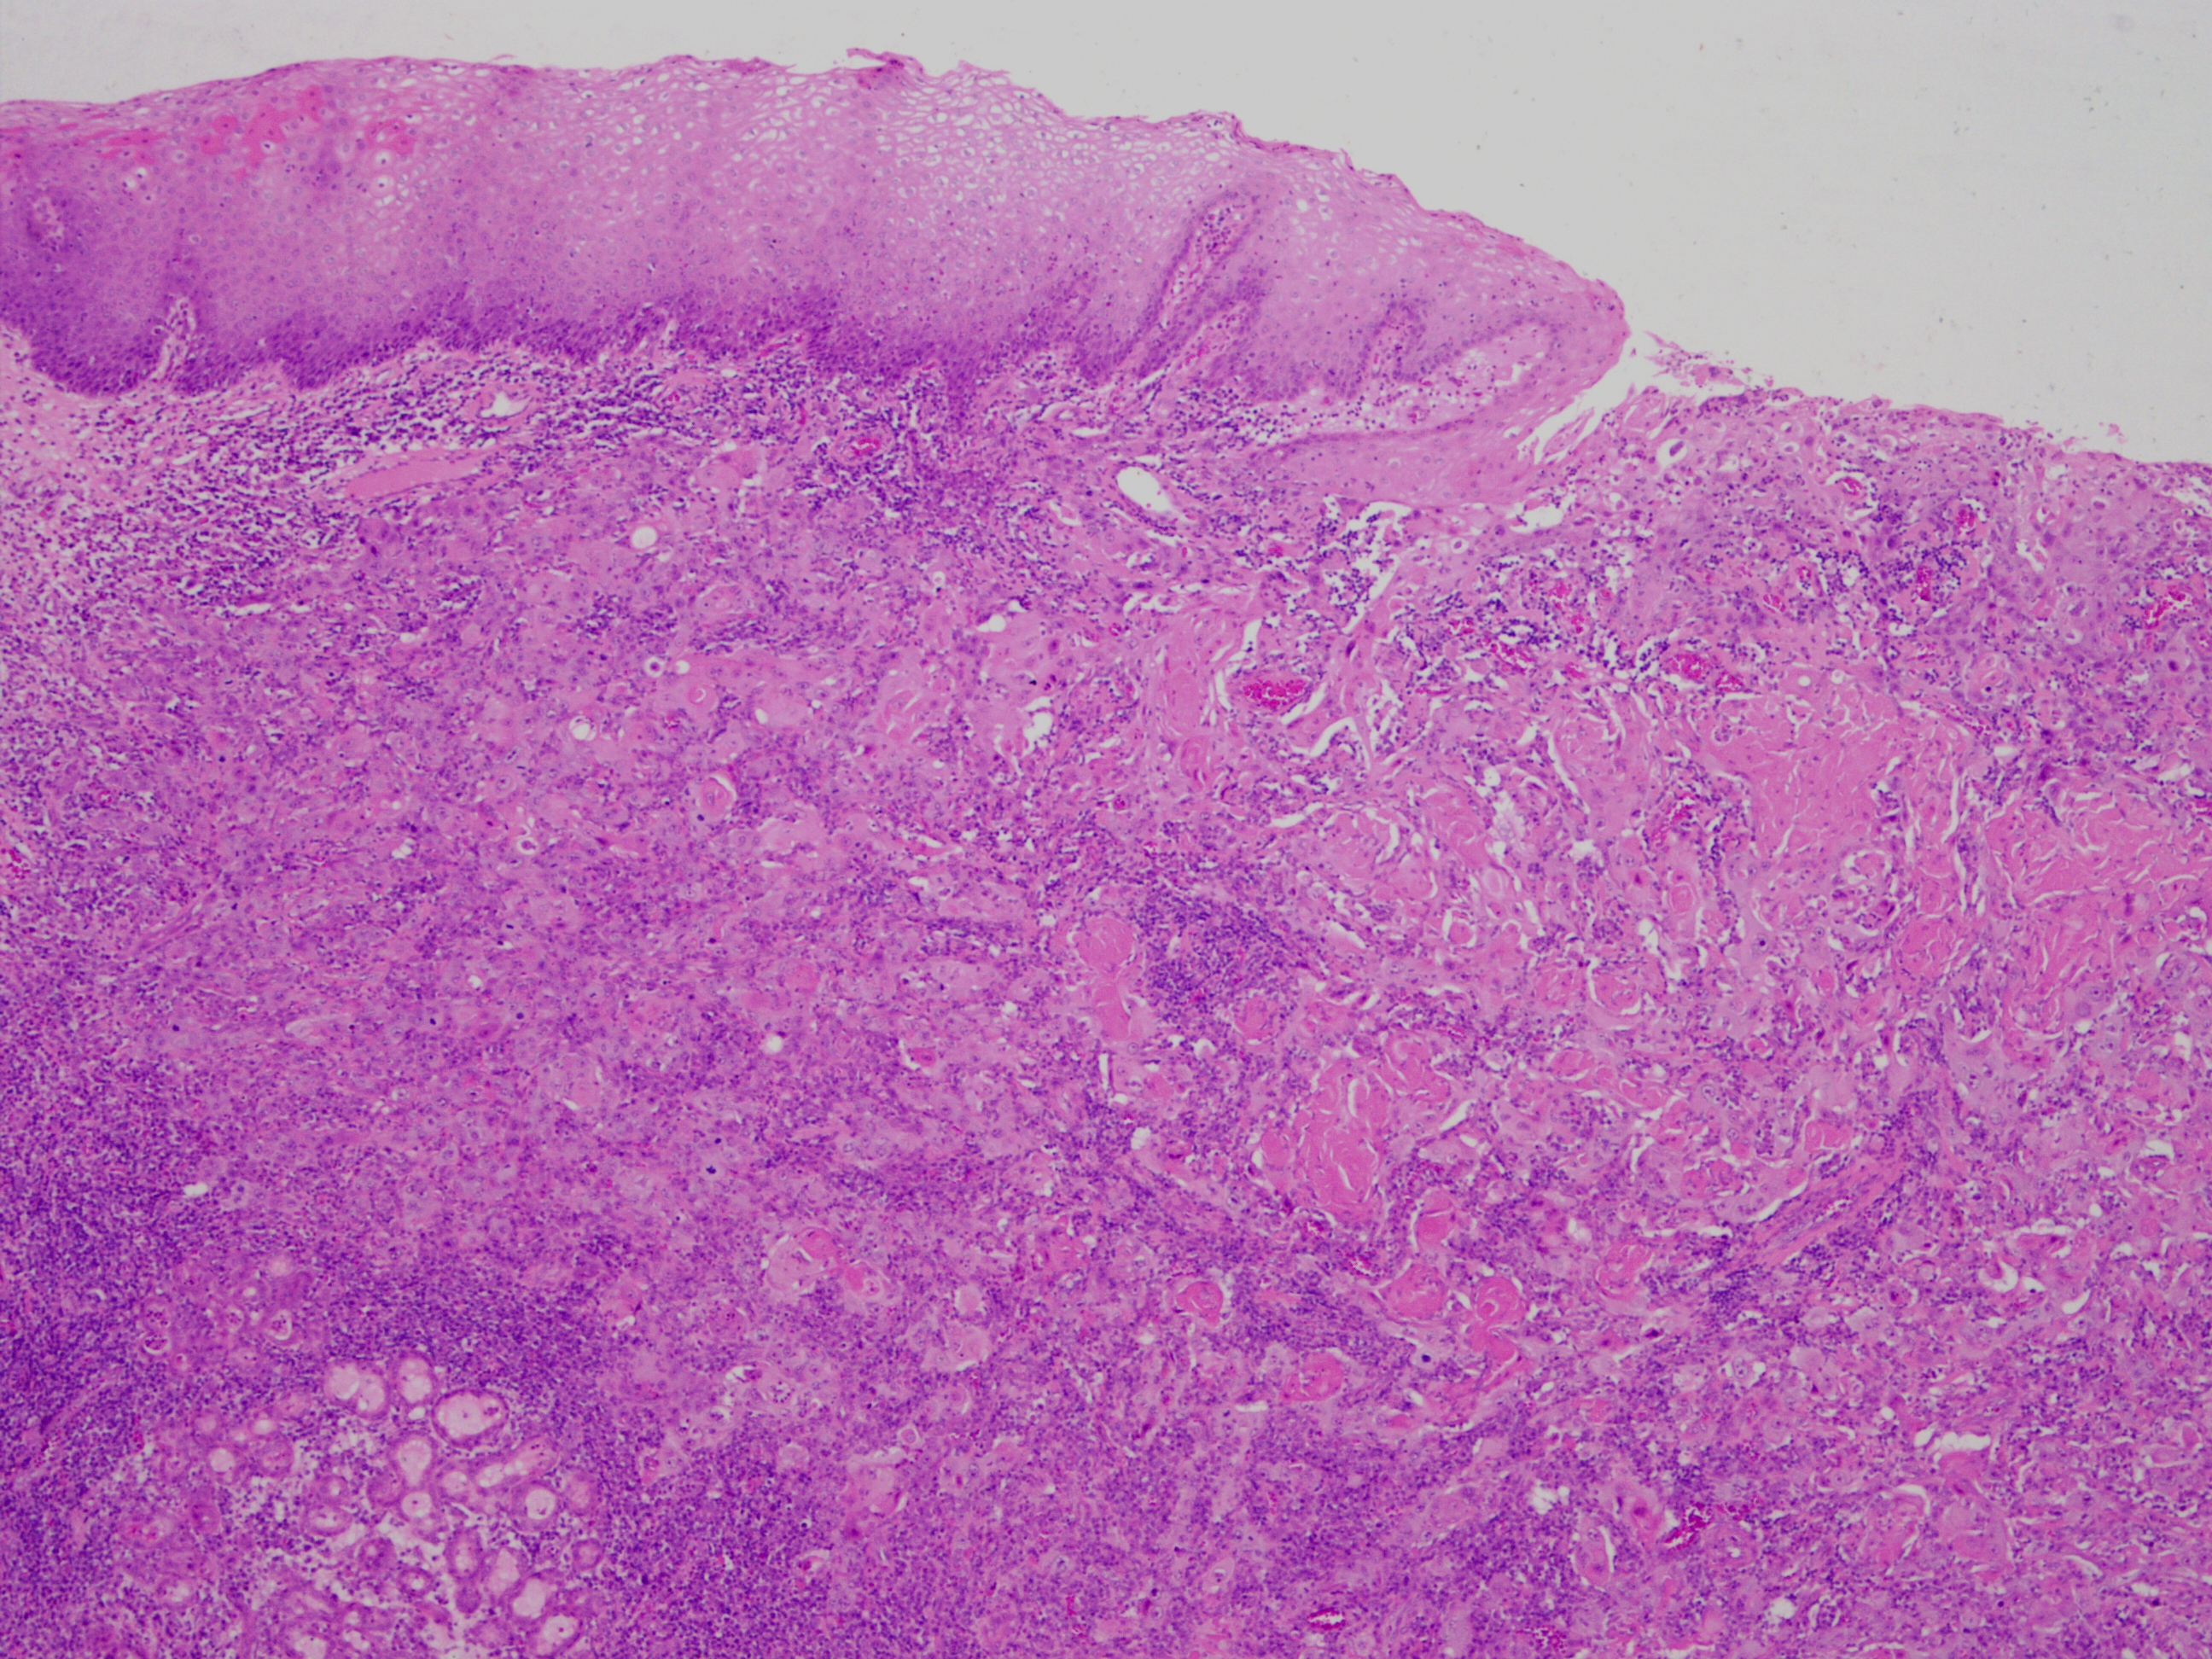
View 1: original magnification ×40.
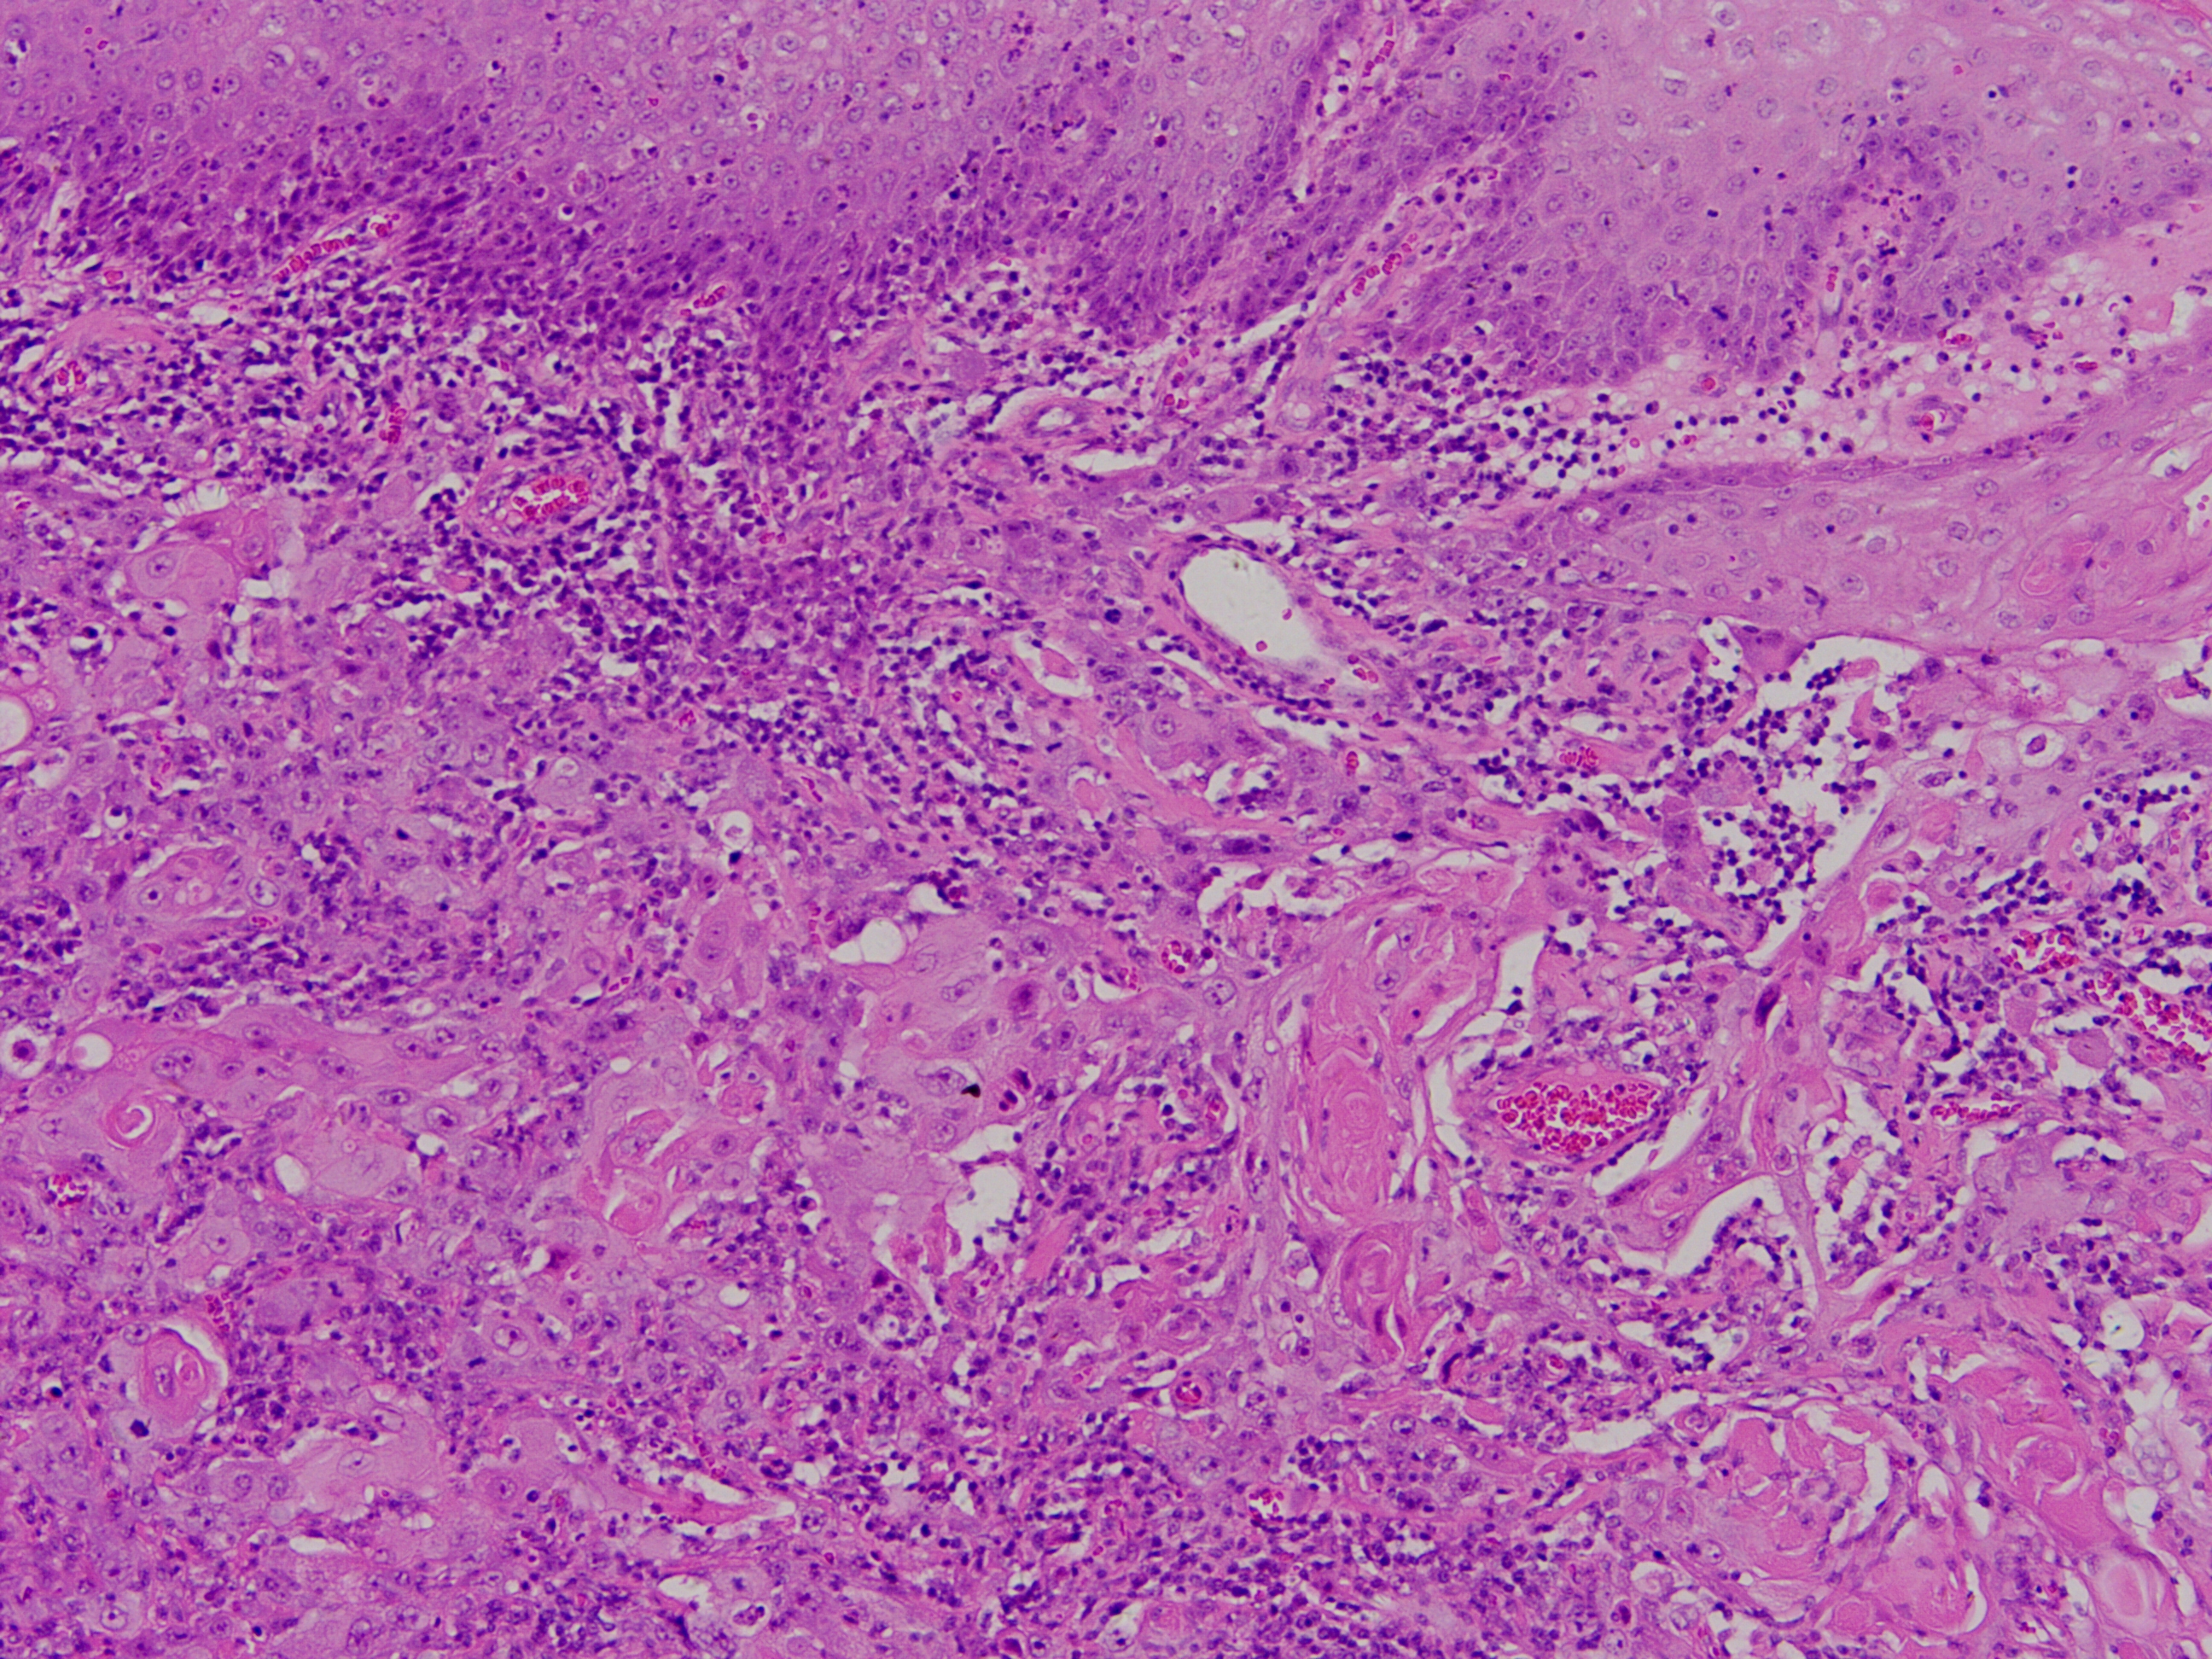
View 2: original magnification ×100.
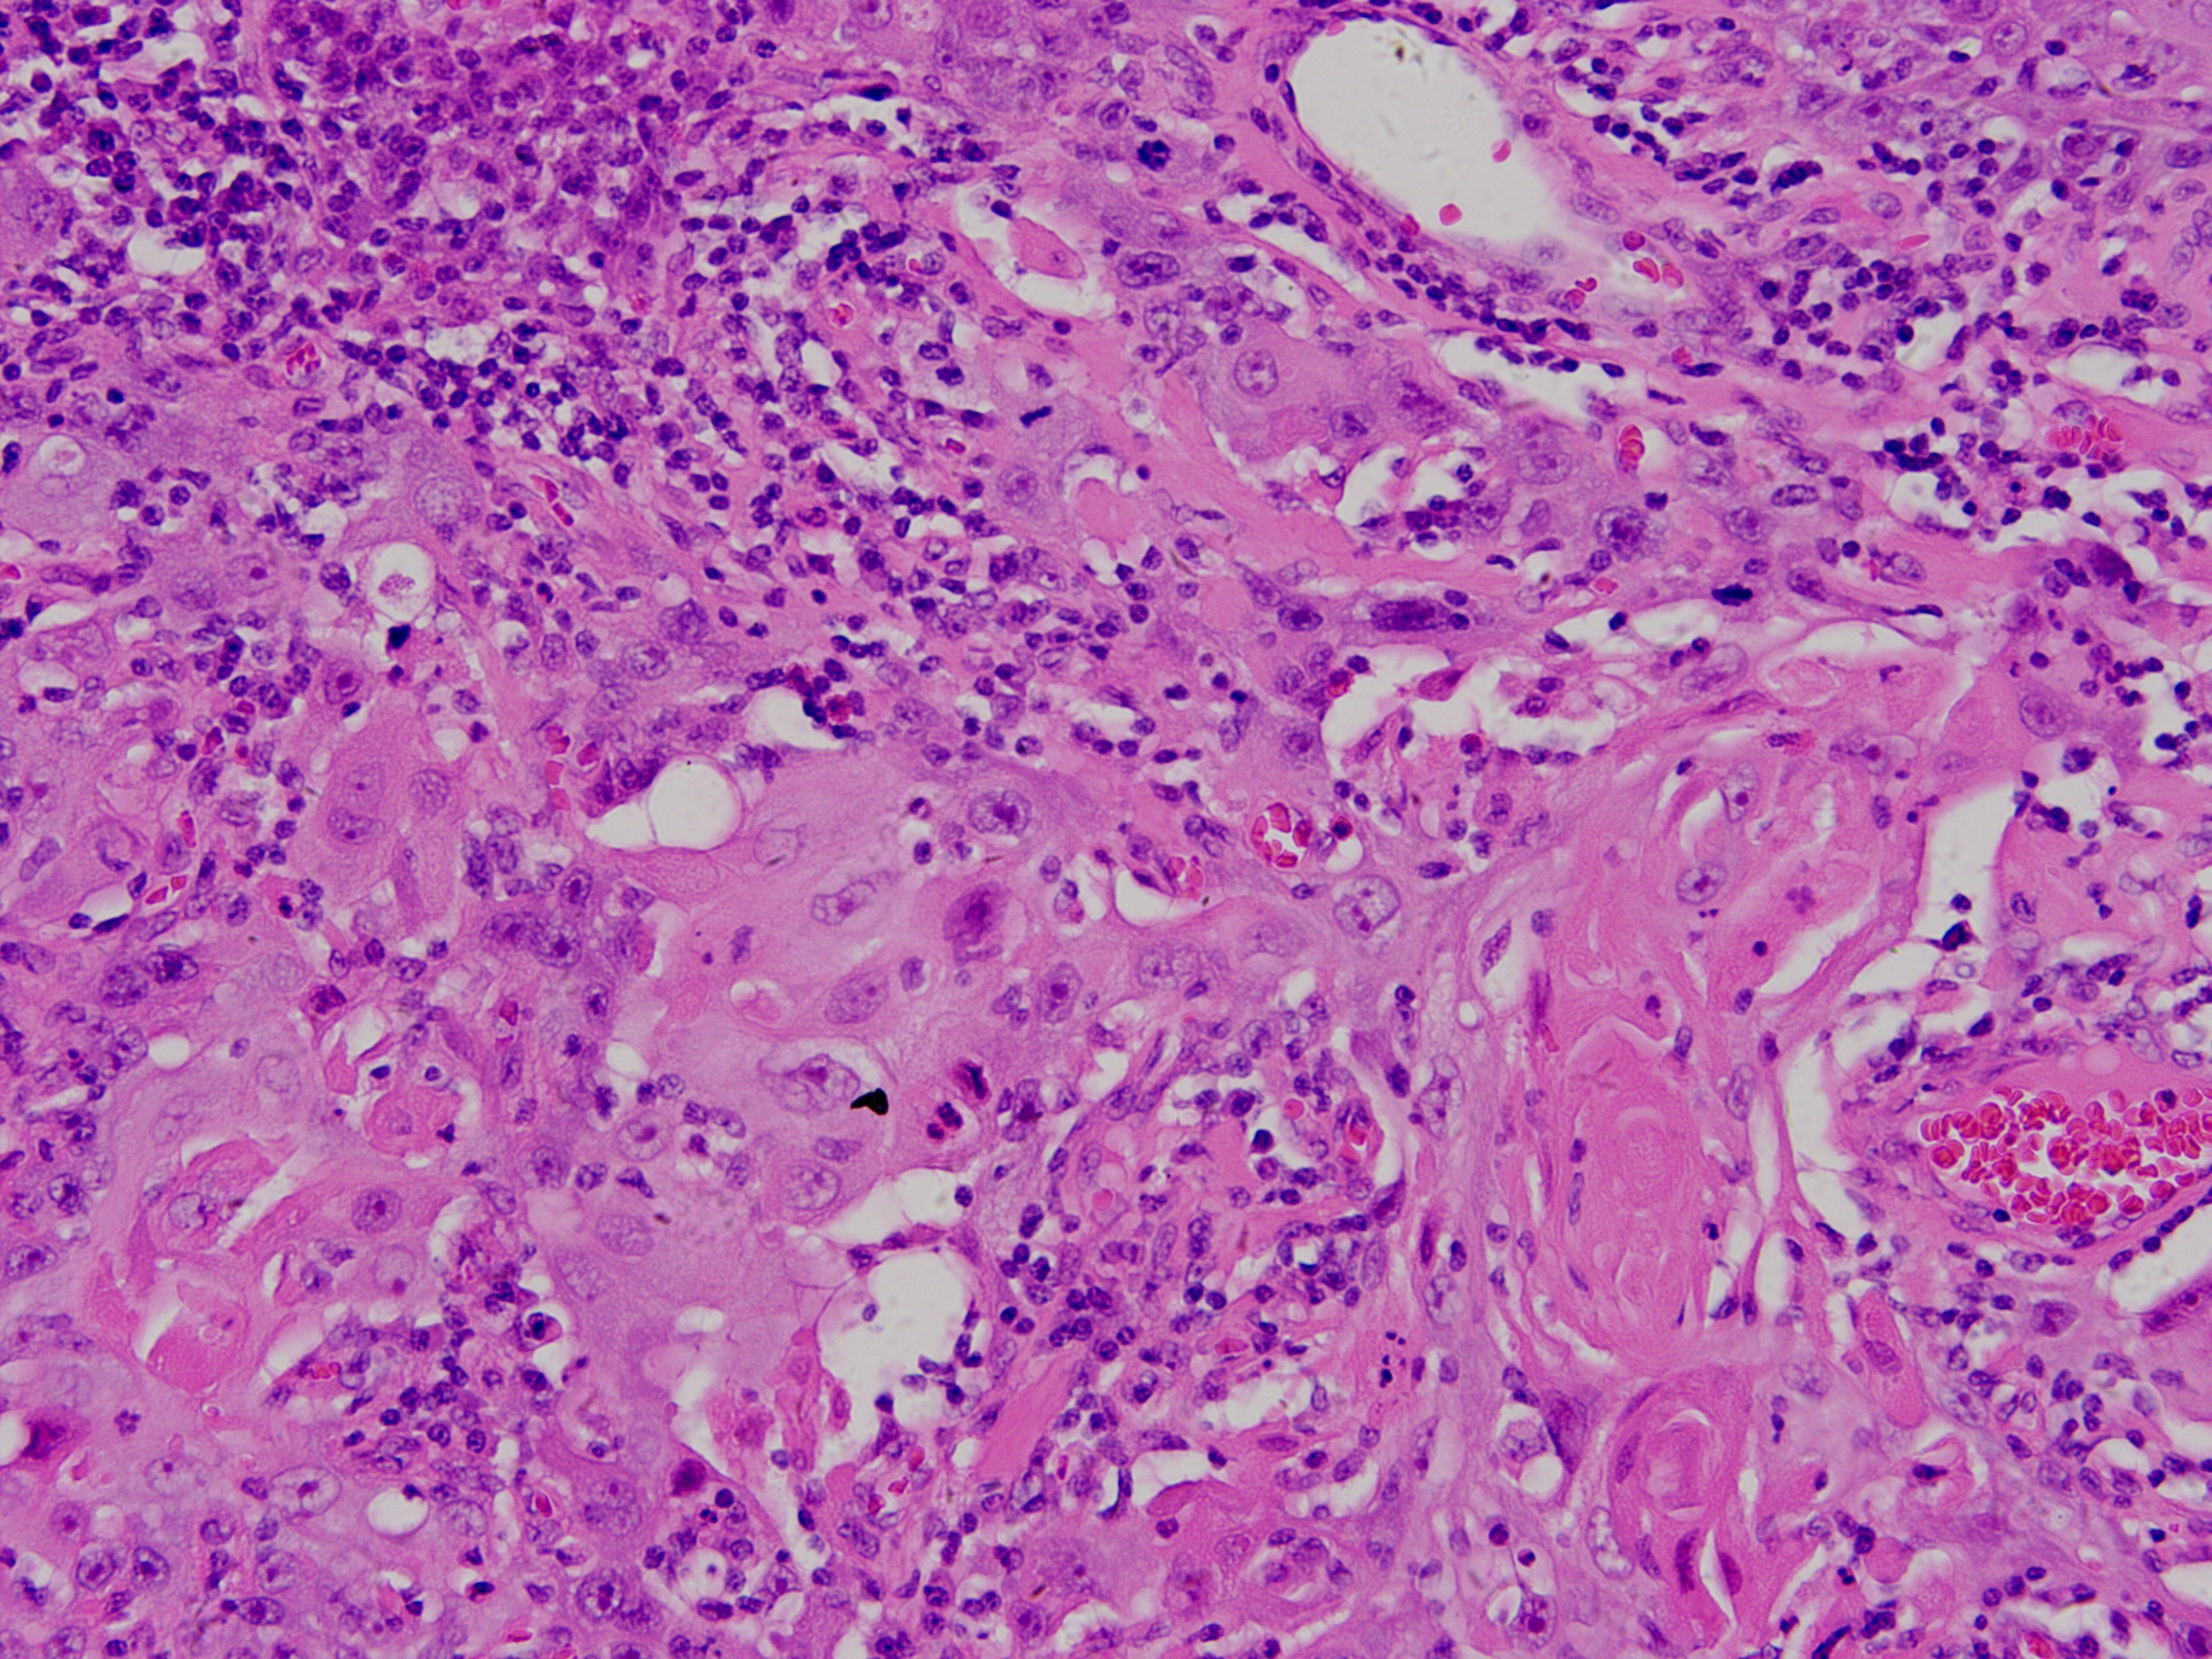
View 3: original magnification ×200.
Light microscopy, hematoxylin and eosin stain, tissue from the tongue. In view is the lesion.
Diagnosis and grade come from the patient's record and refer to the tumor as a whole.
{
  "diagnosis": "oral squamous cell carcinoma",
  "differentiation": "moderately differentiated"
}